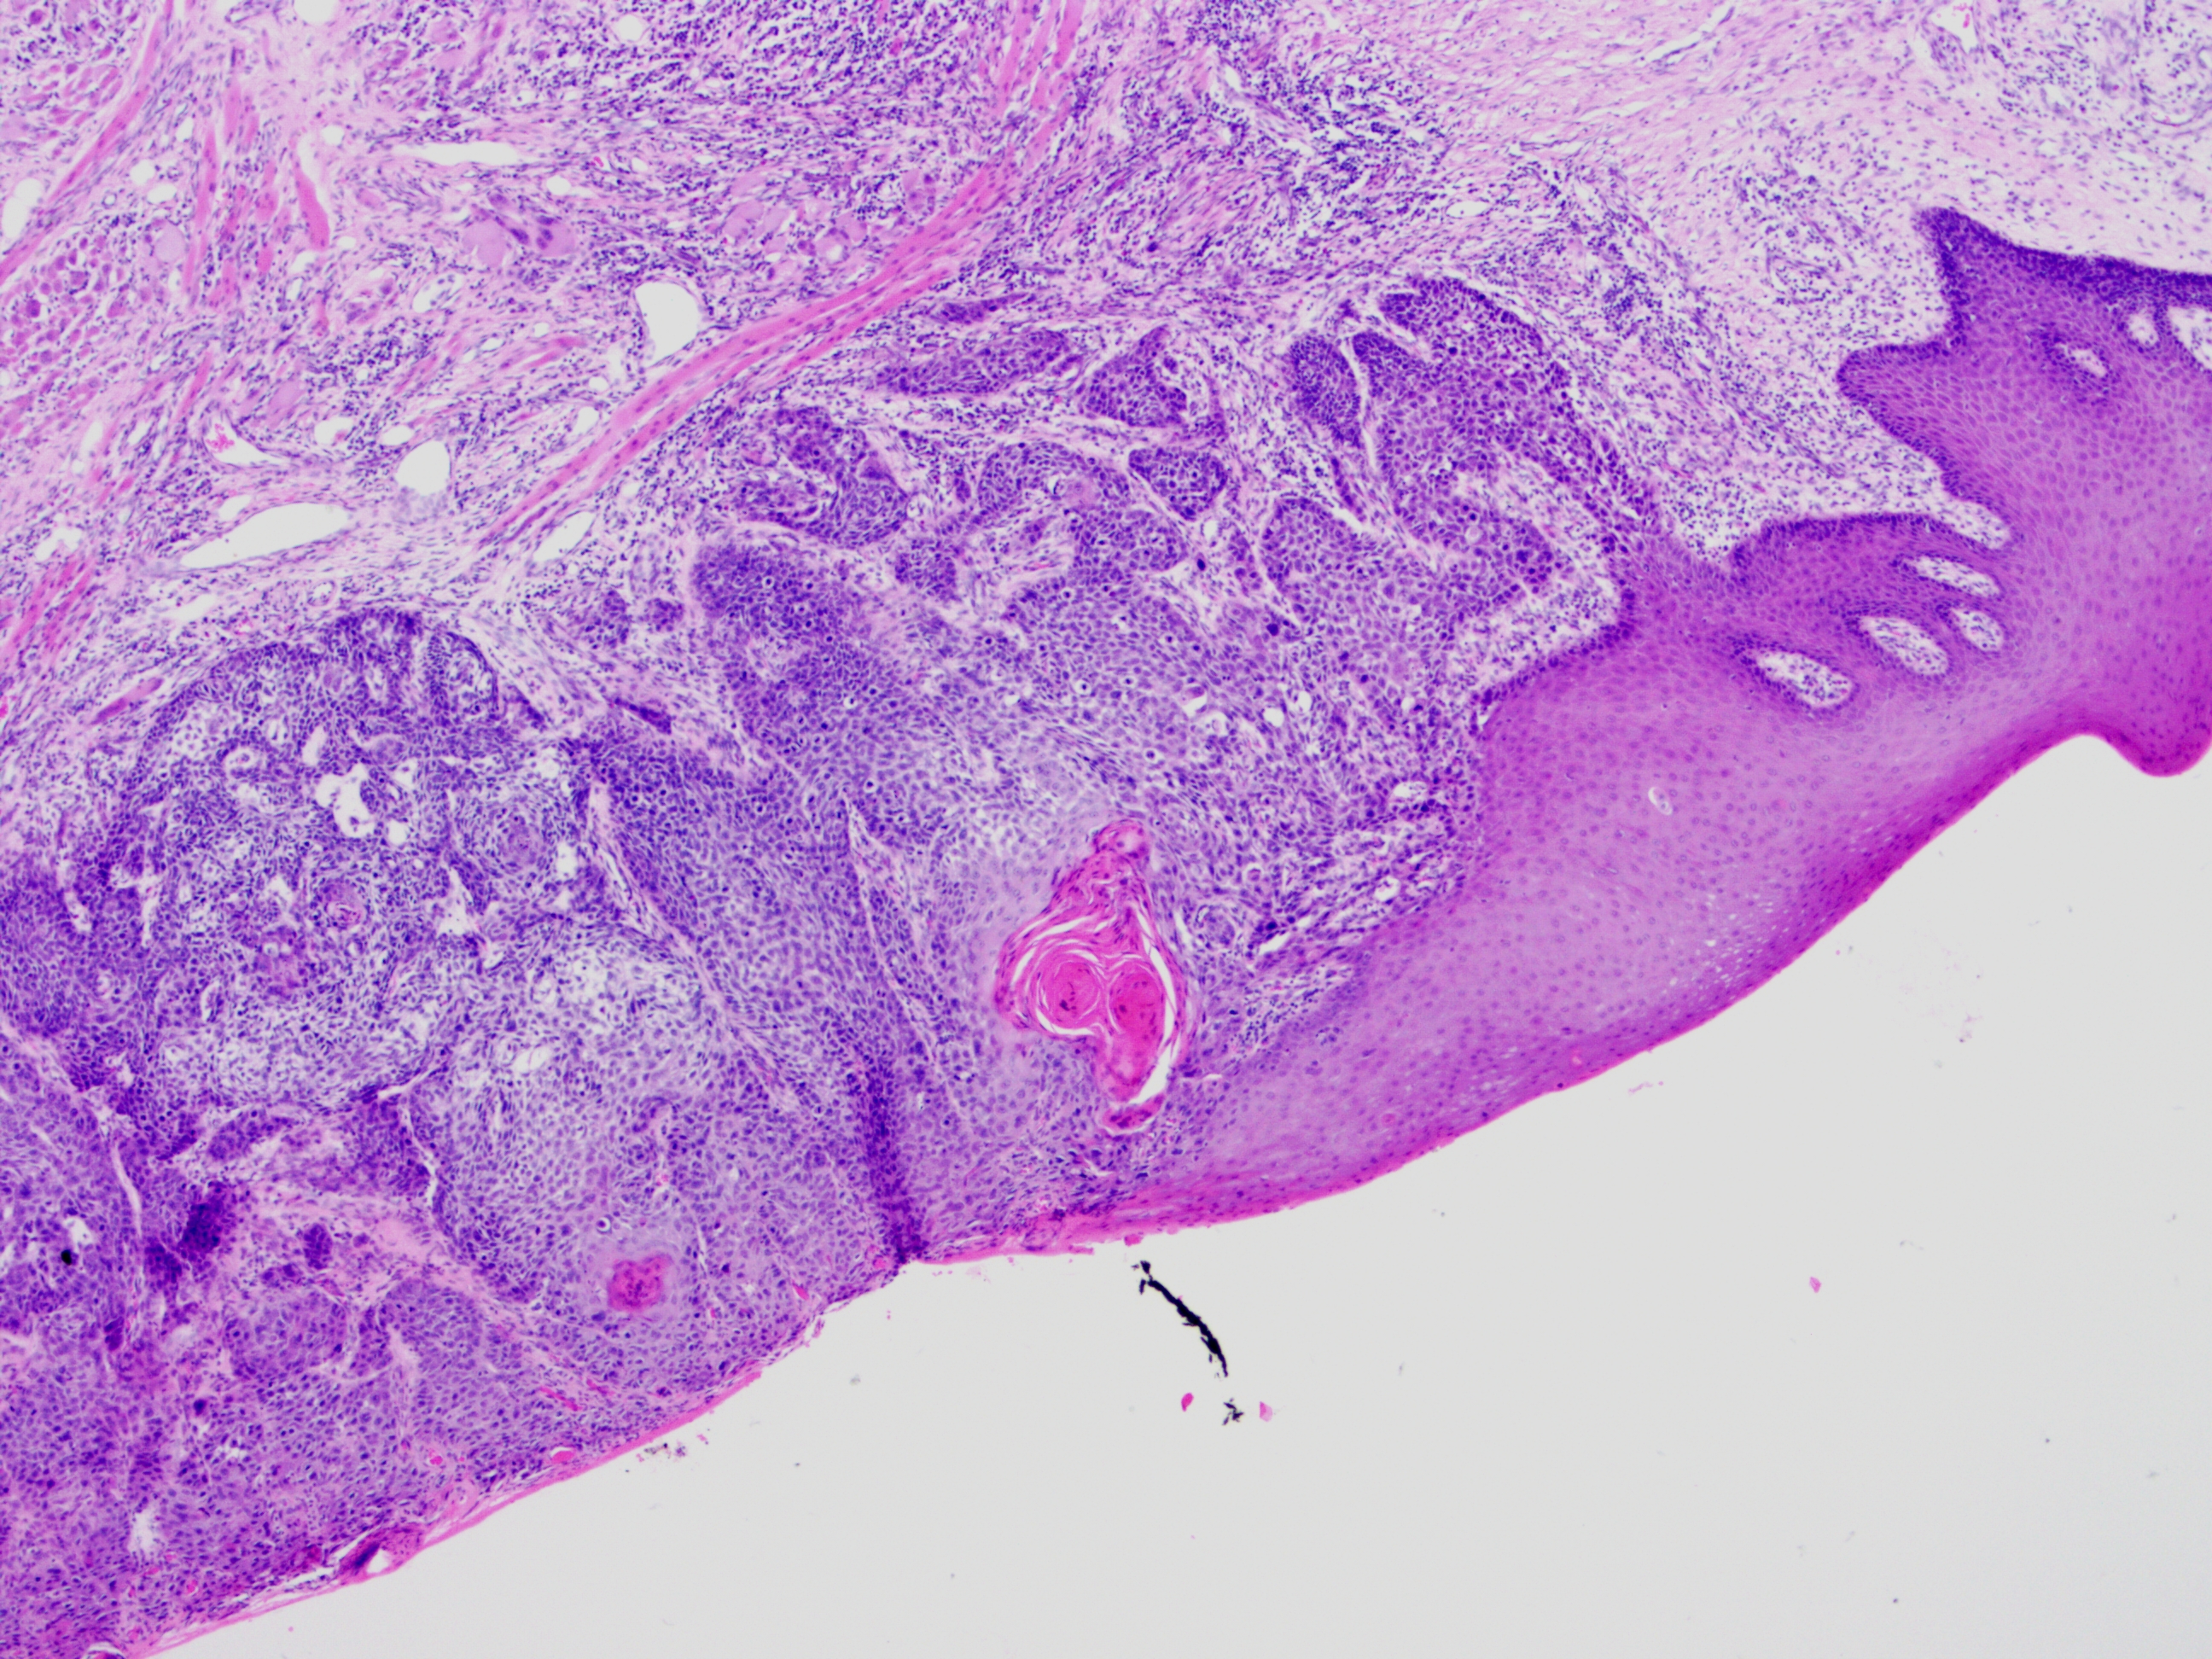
Figure 1. H&E, ×40.
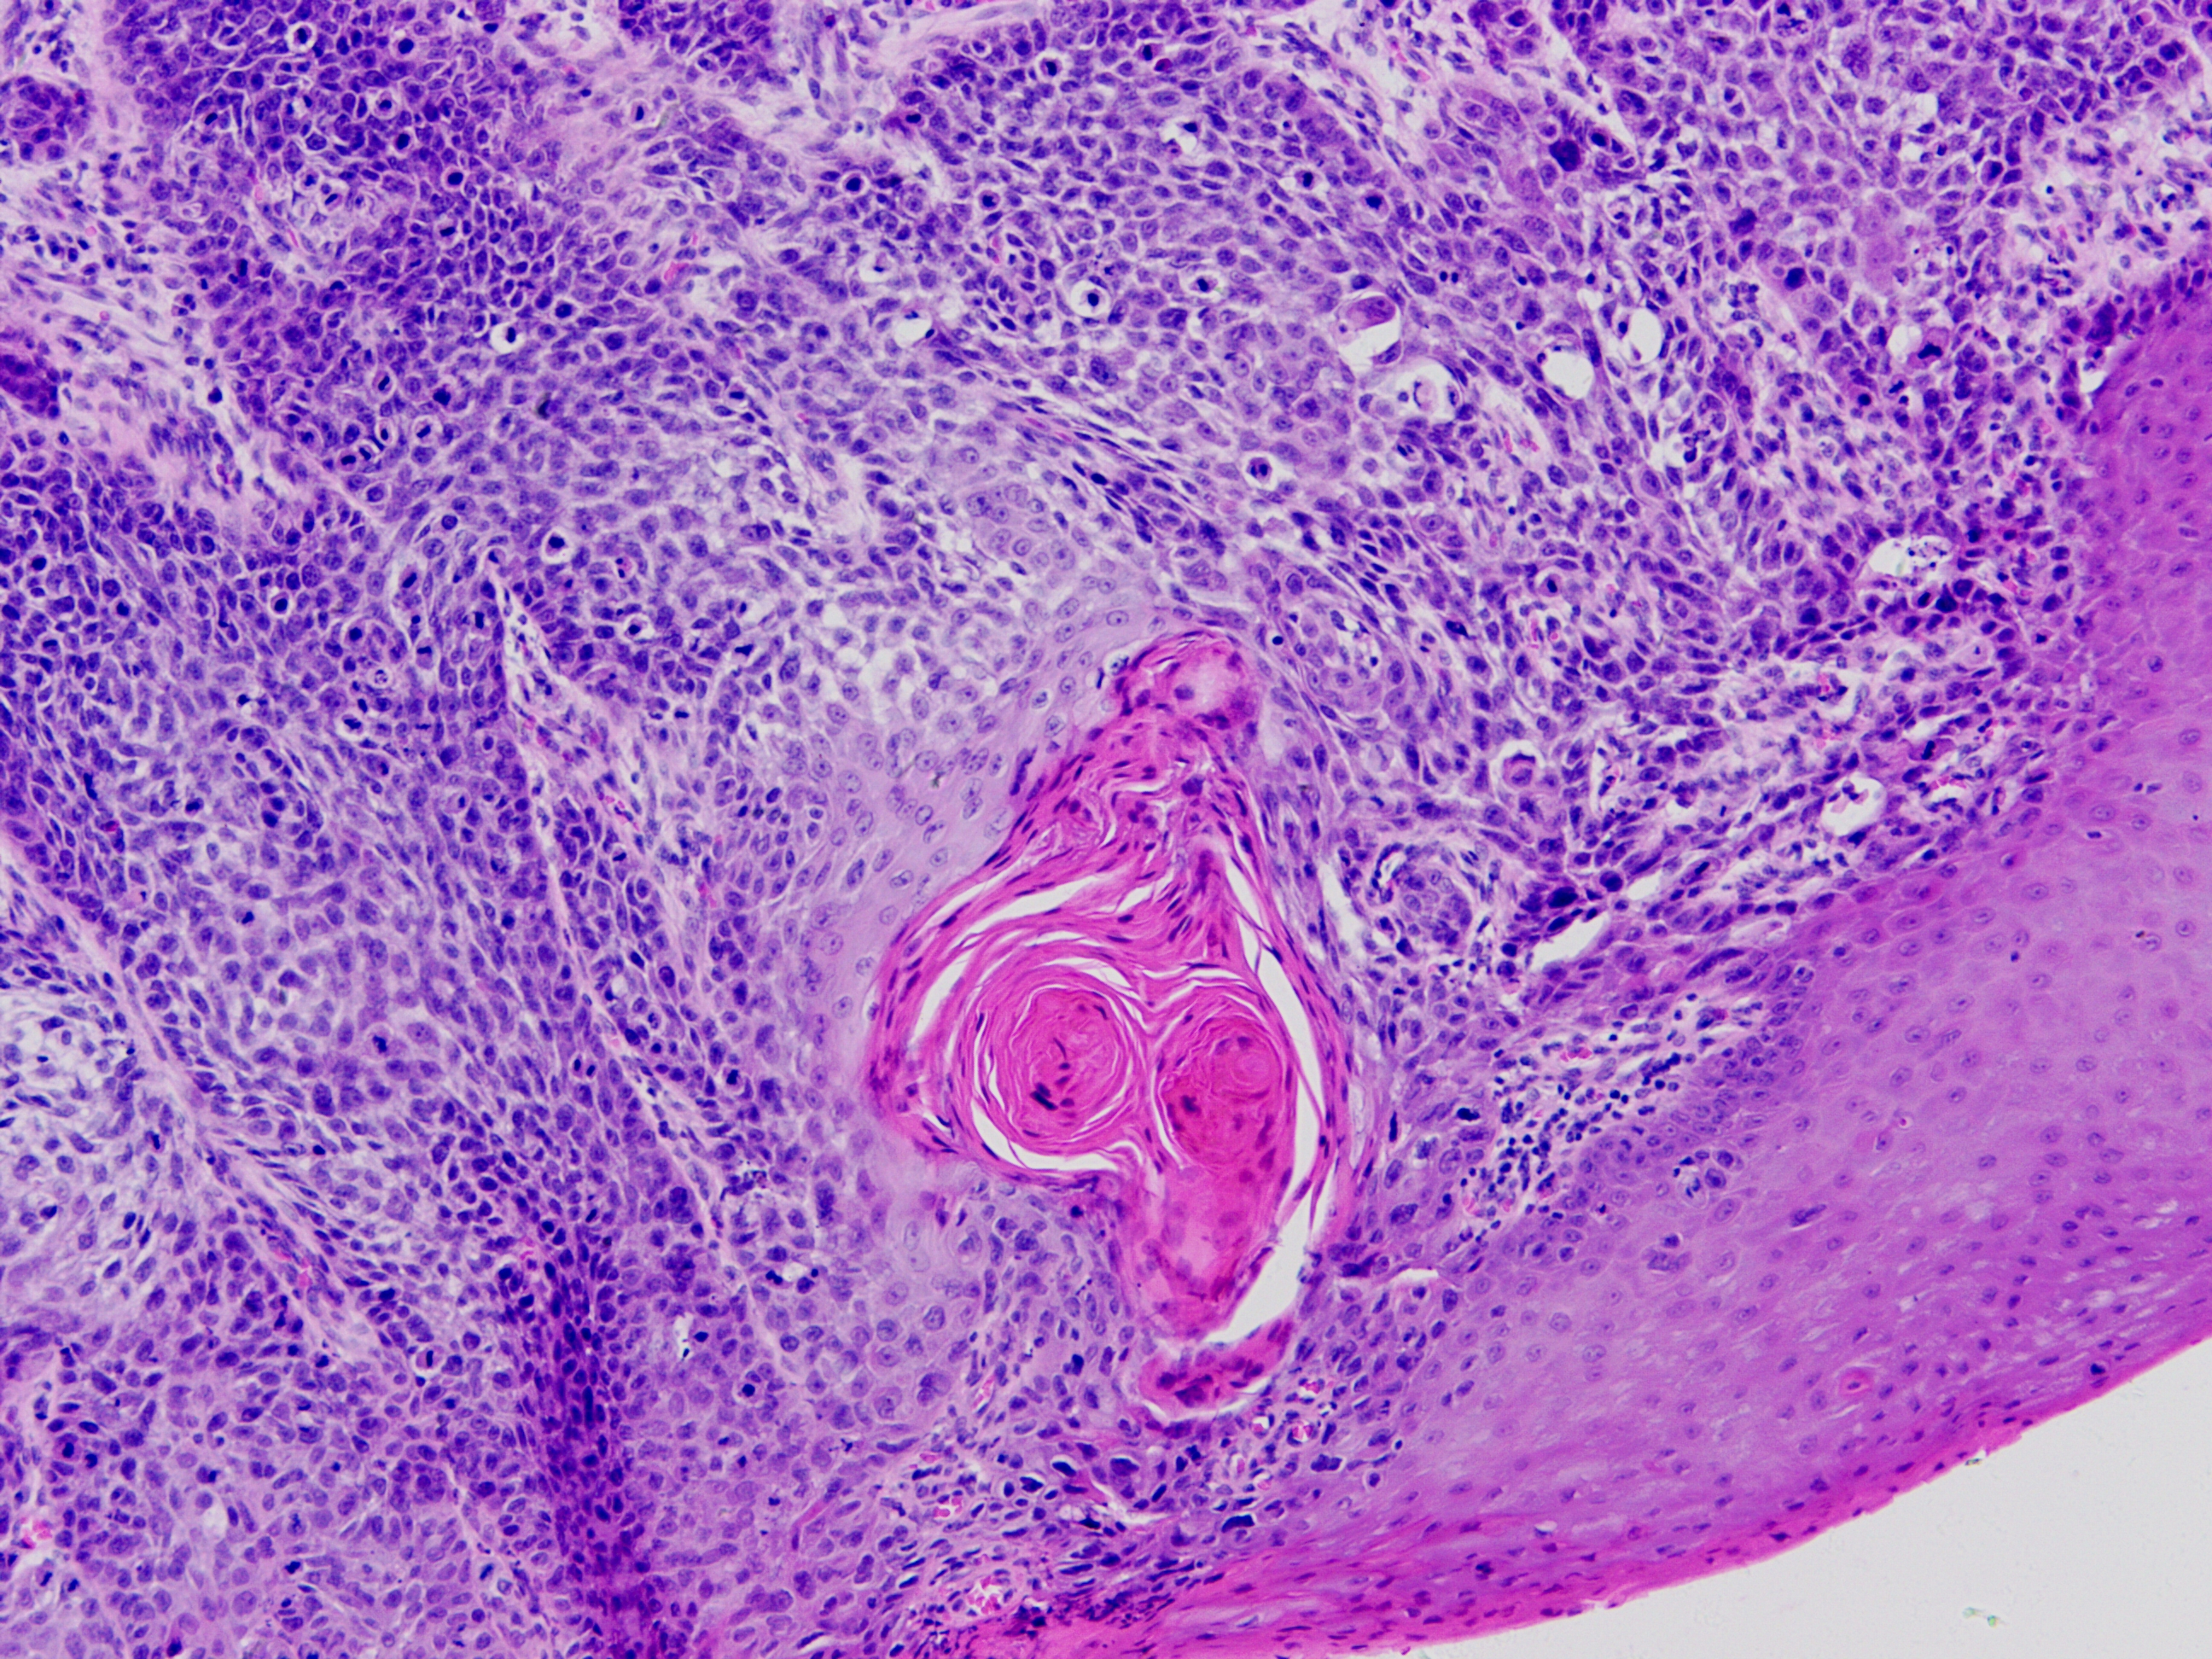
Figure 2. H&E, ×100.
Histology of a lesion of the tongue (H&E). The pathologist photographed the tumor core.
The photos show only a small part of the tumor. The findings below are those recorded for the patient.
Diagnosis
Moderately differentiated squamous cell carcinoma (G2).
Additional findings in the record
The record does not list vascular invasion, perineural invasion (PNI) or metastasis to head and neck lymph nodes. The surgical margin was clear of tumor.